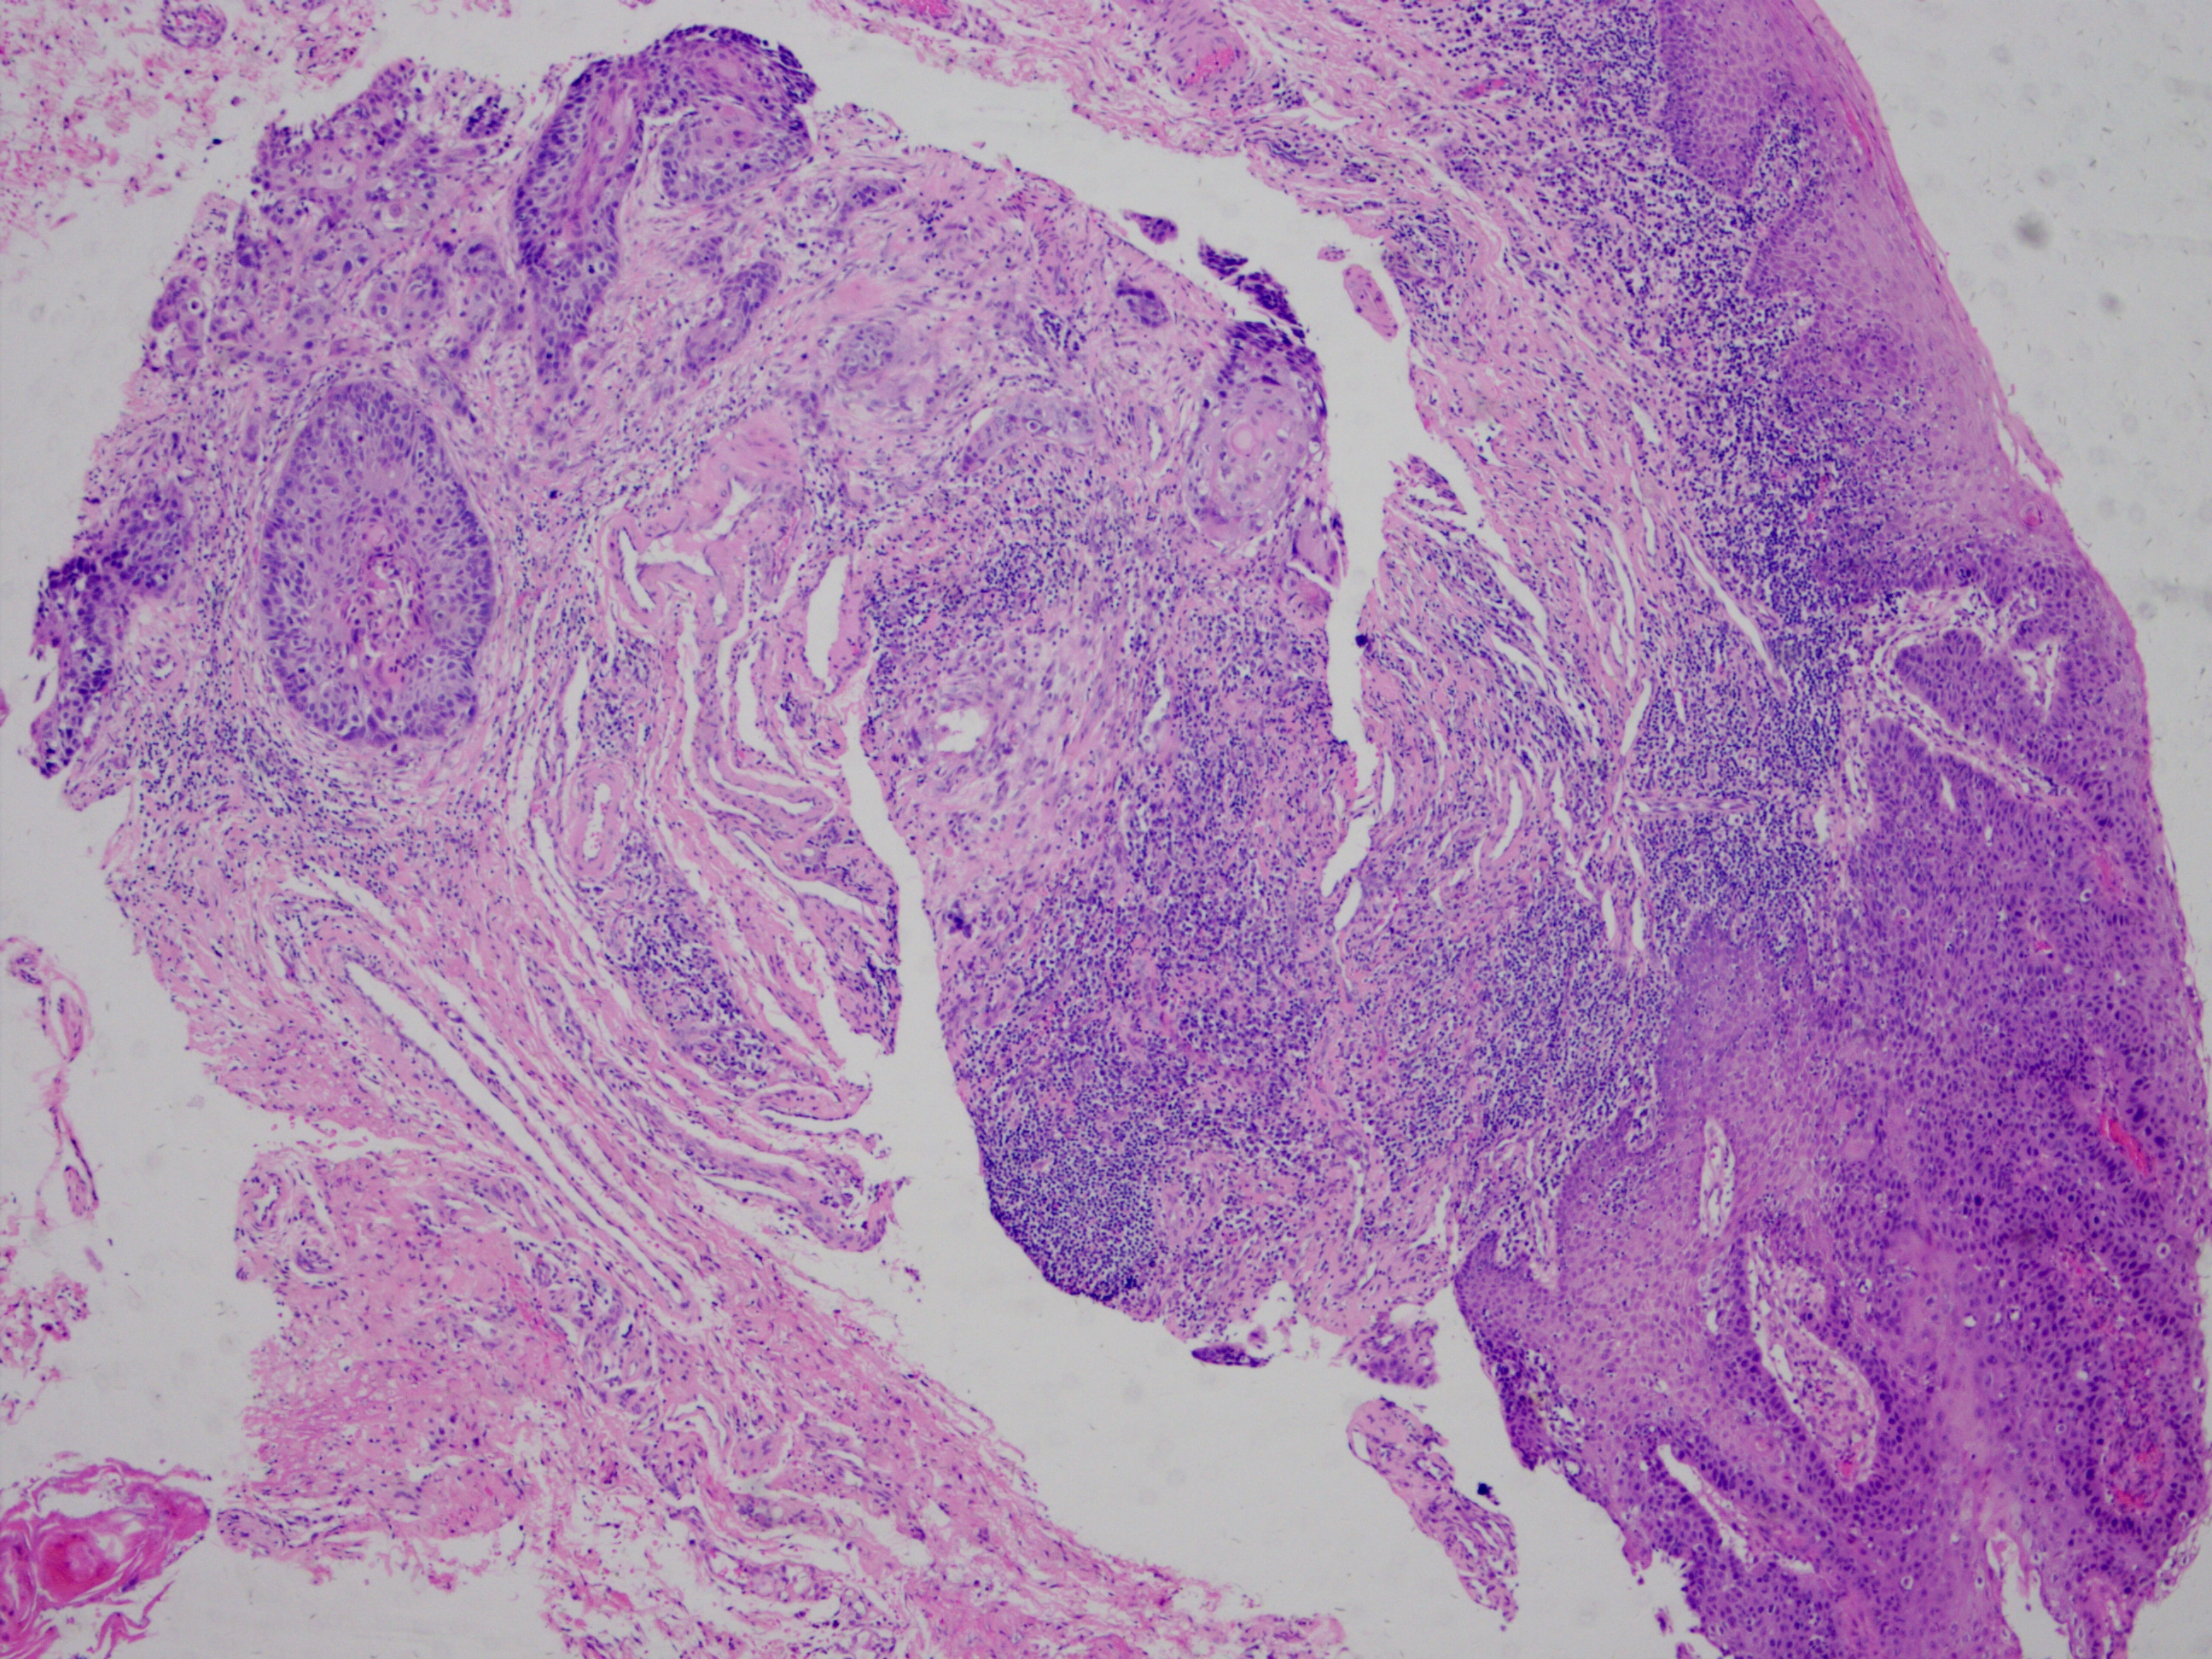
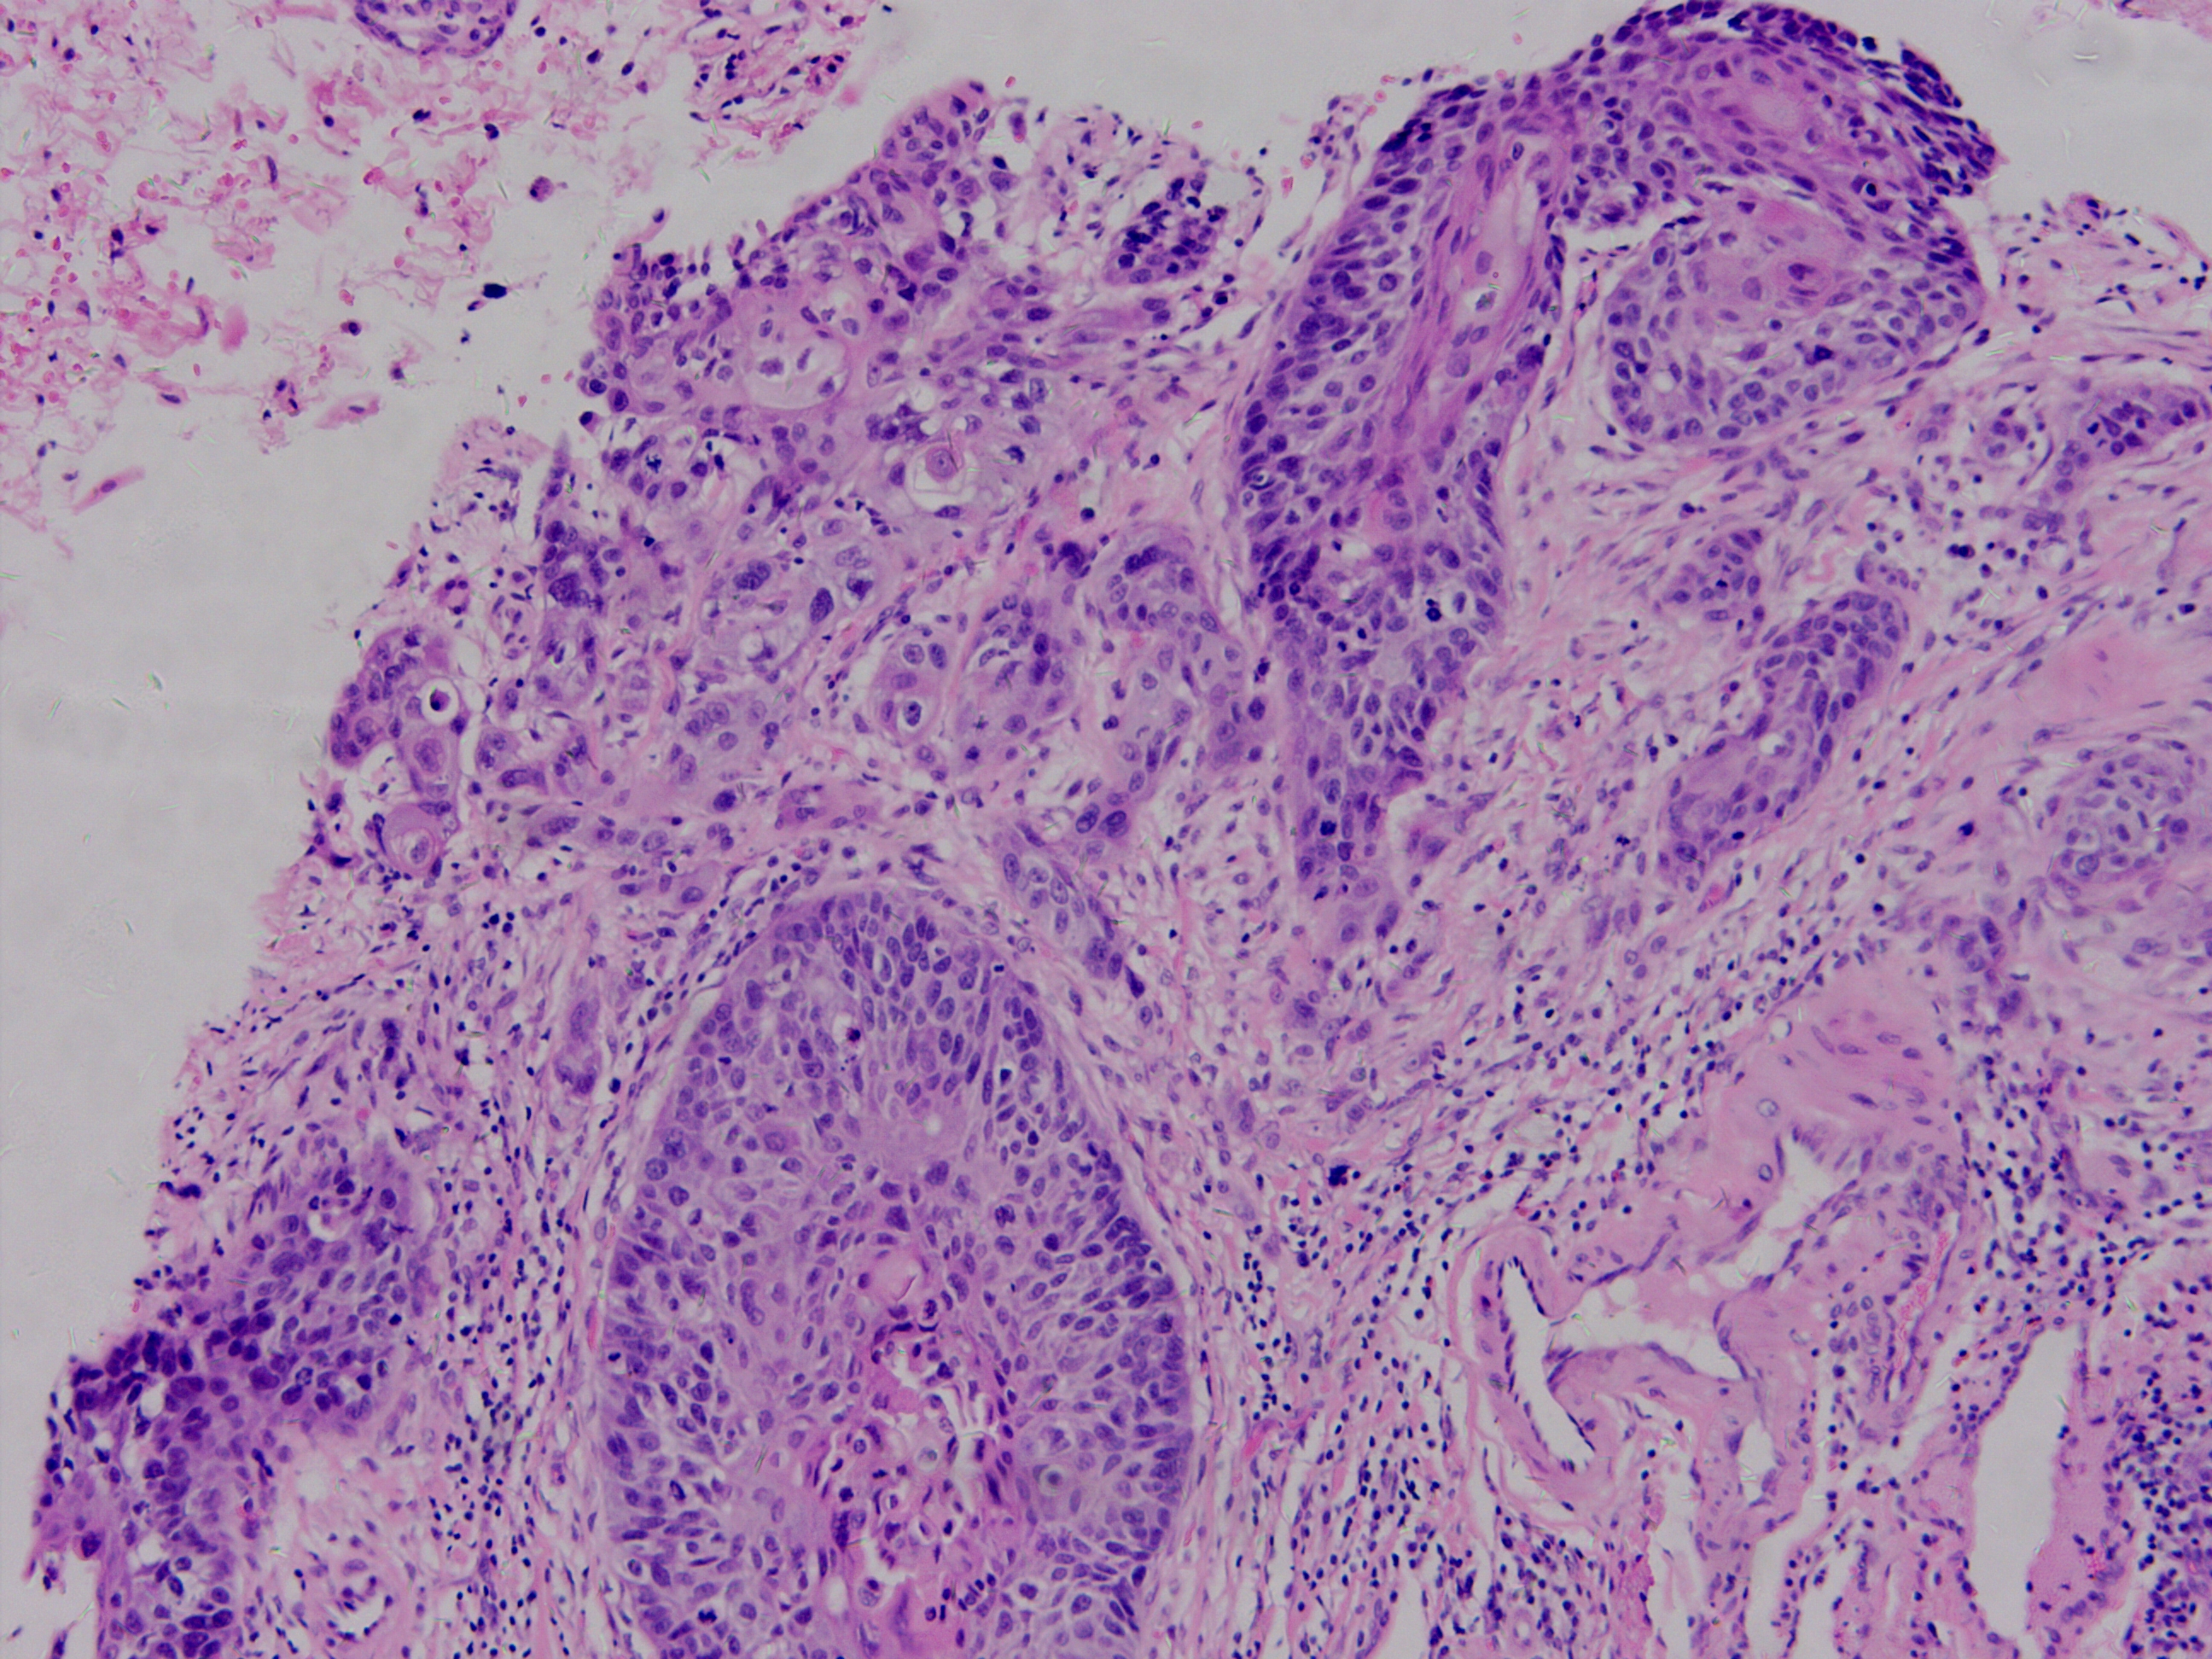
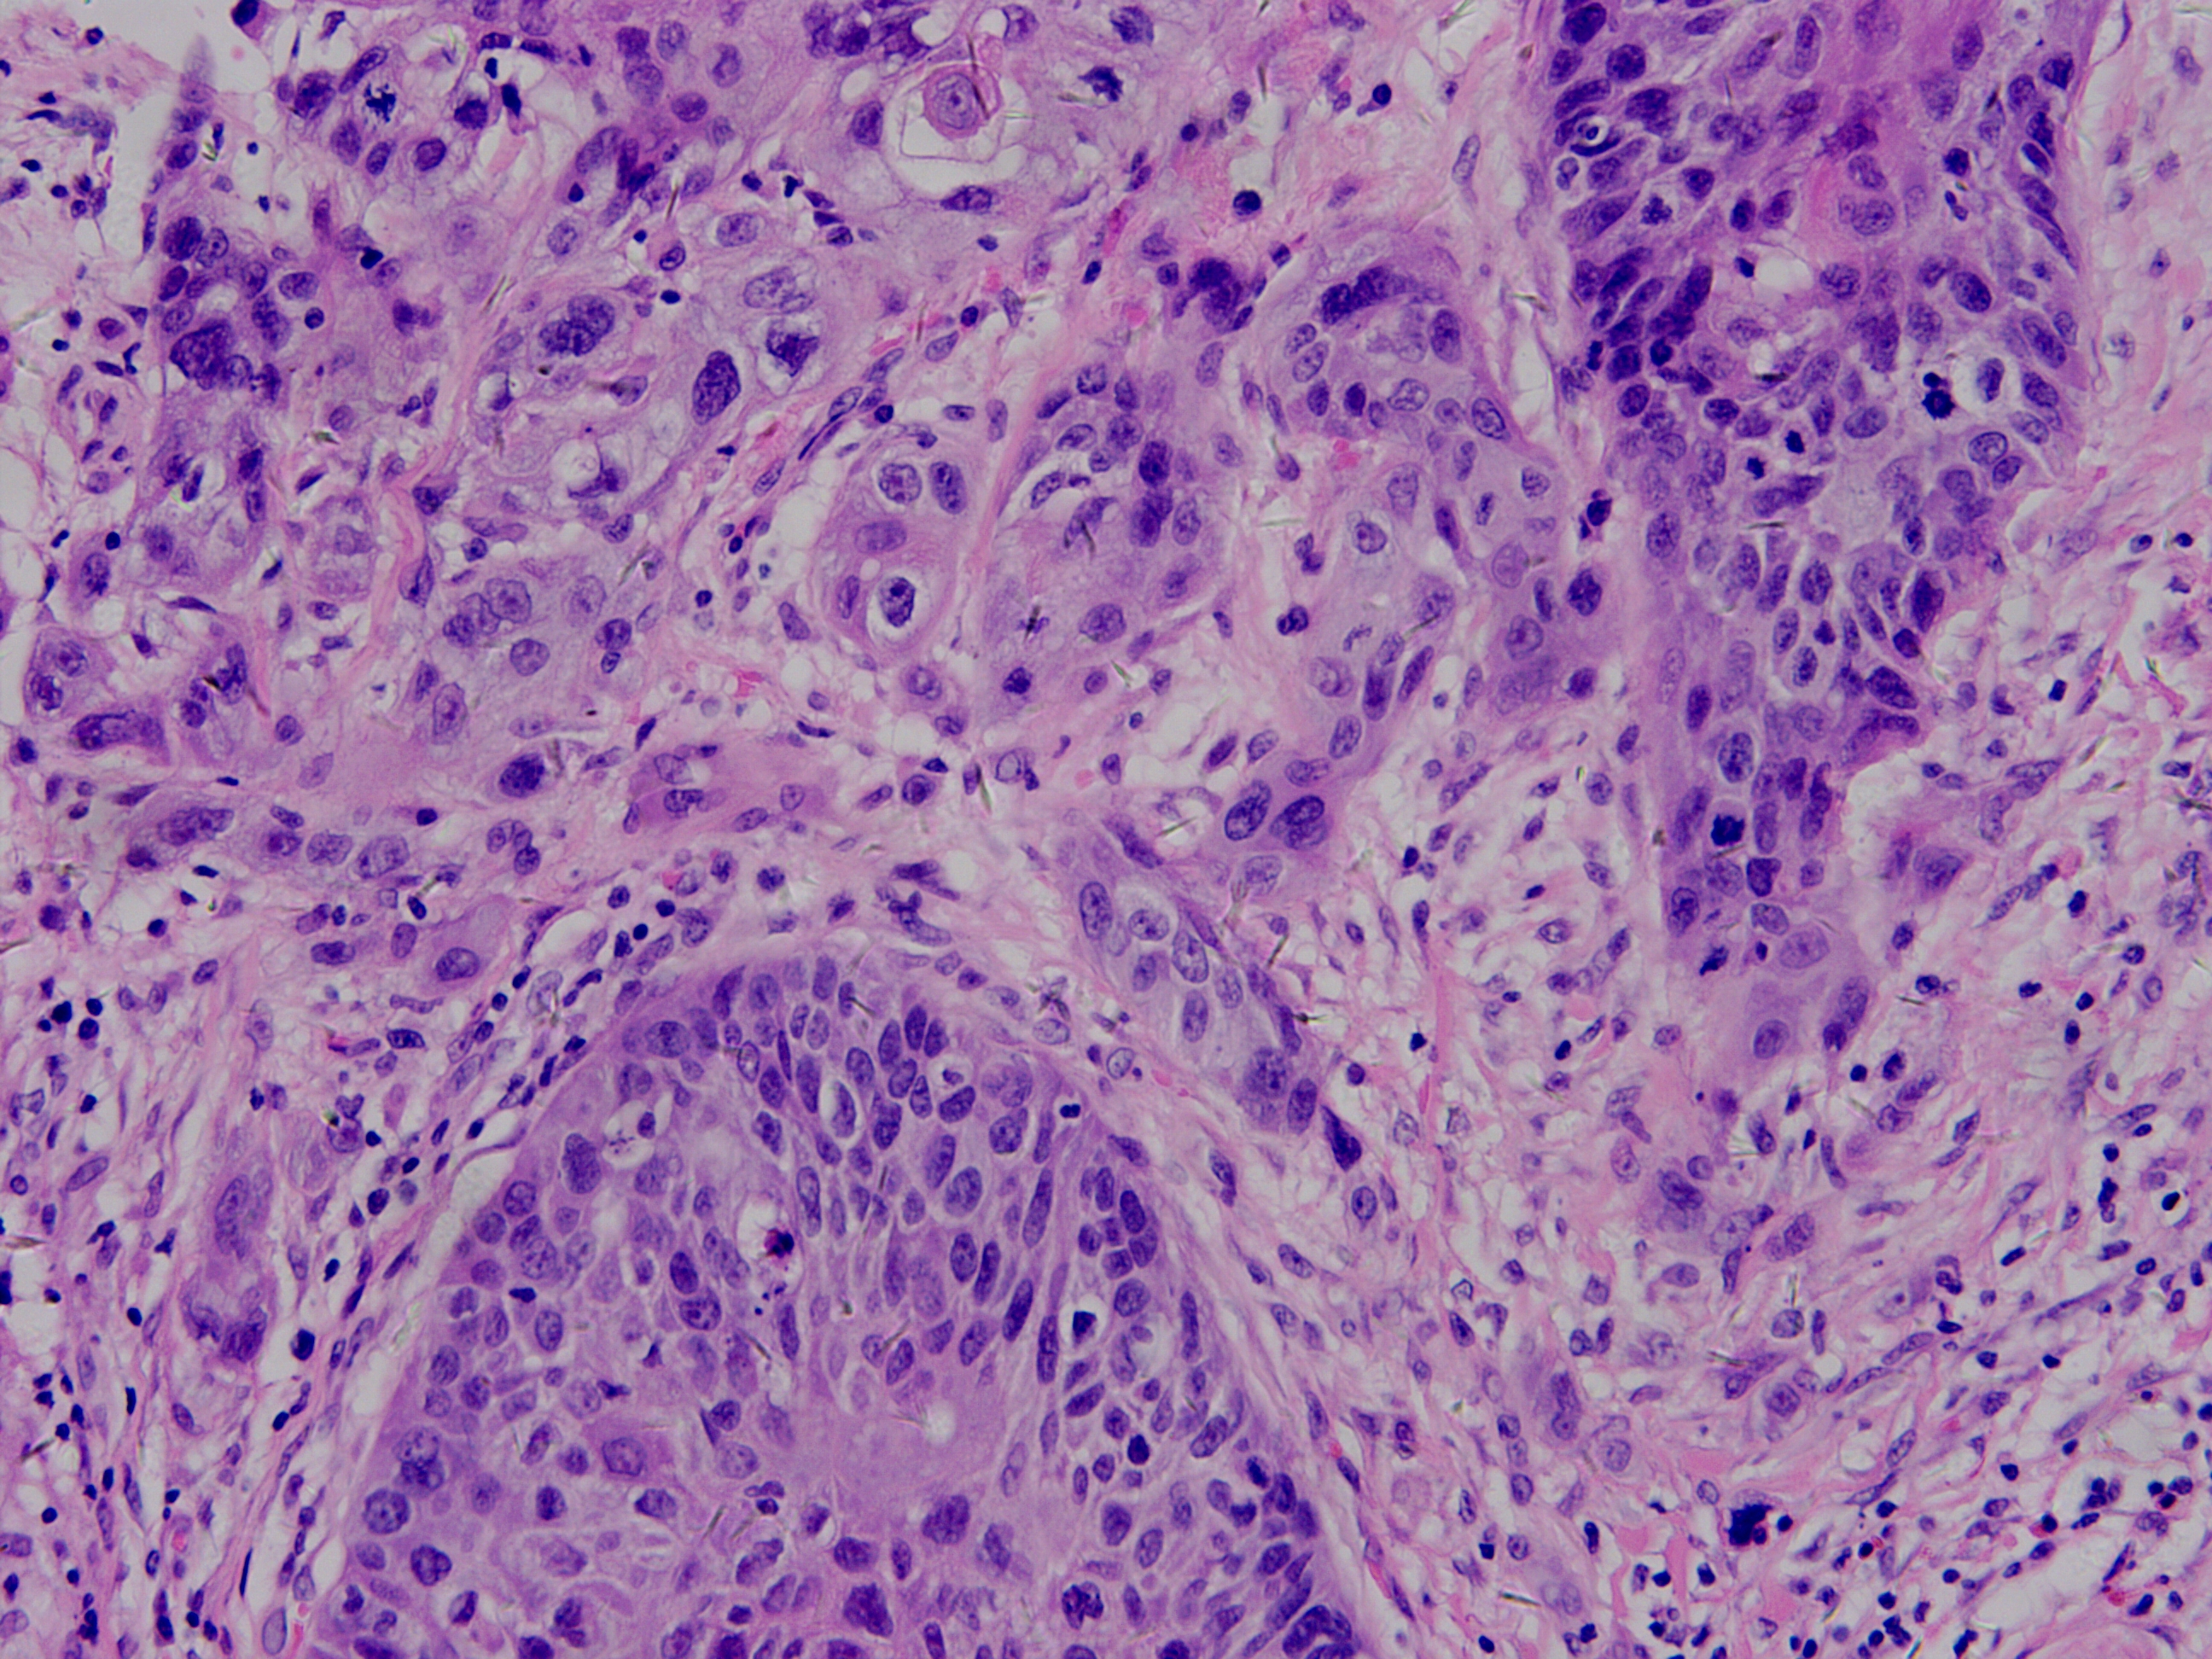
Three microscope photos at original magnifications of x40, x100 and x200, in that order: a lesion removed from the mouth or throat, stained with H&E, showing the lesion.
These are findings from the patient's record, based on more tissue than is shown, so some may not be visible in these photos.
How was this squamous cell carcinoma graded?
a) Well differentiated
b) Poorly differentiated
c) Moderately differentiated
Answer: c) Moderately differentiated.
No evidence of vascular invasion, perineural invasion (PNI) or metastasis to head and neck lymph nodes is recorded. The resection margin was clear of tumor.